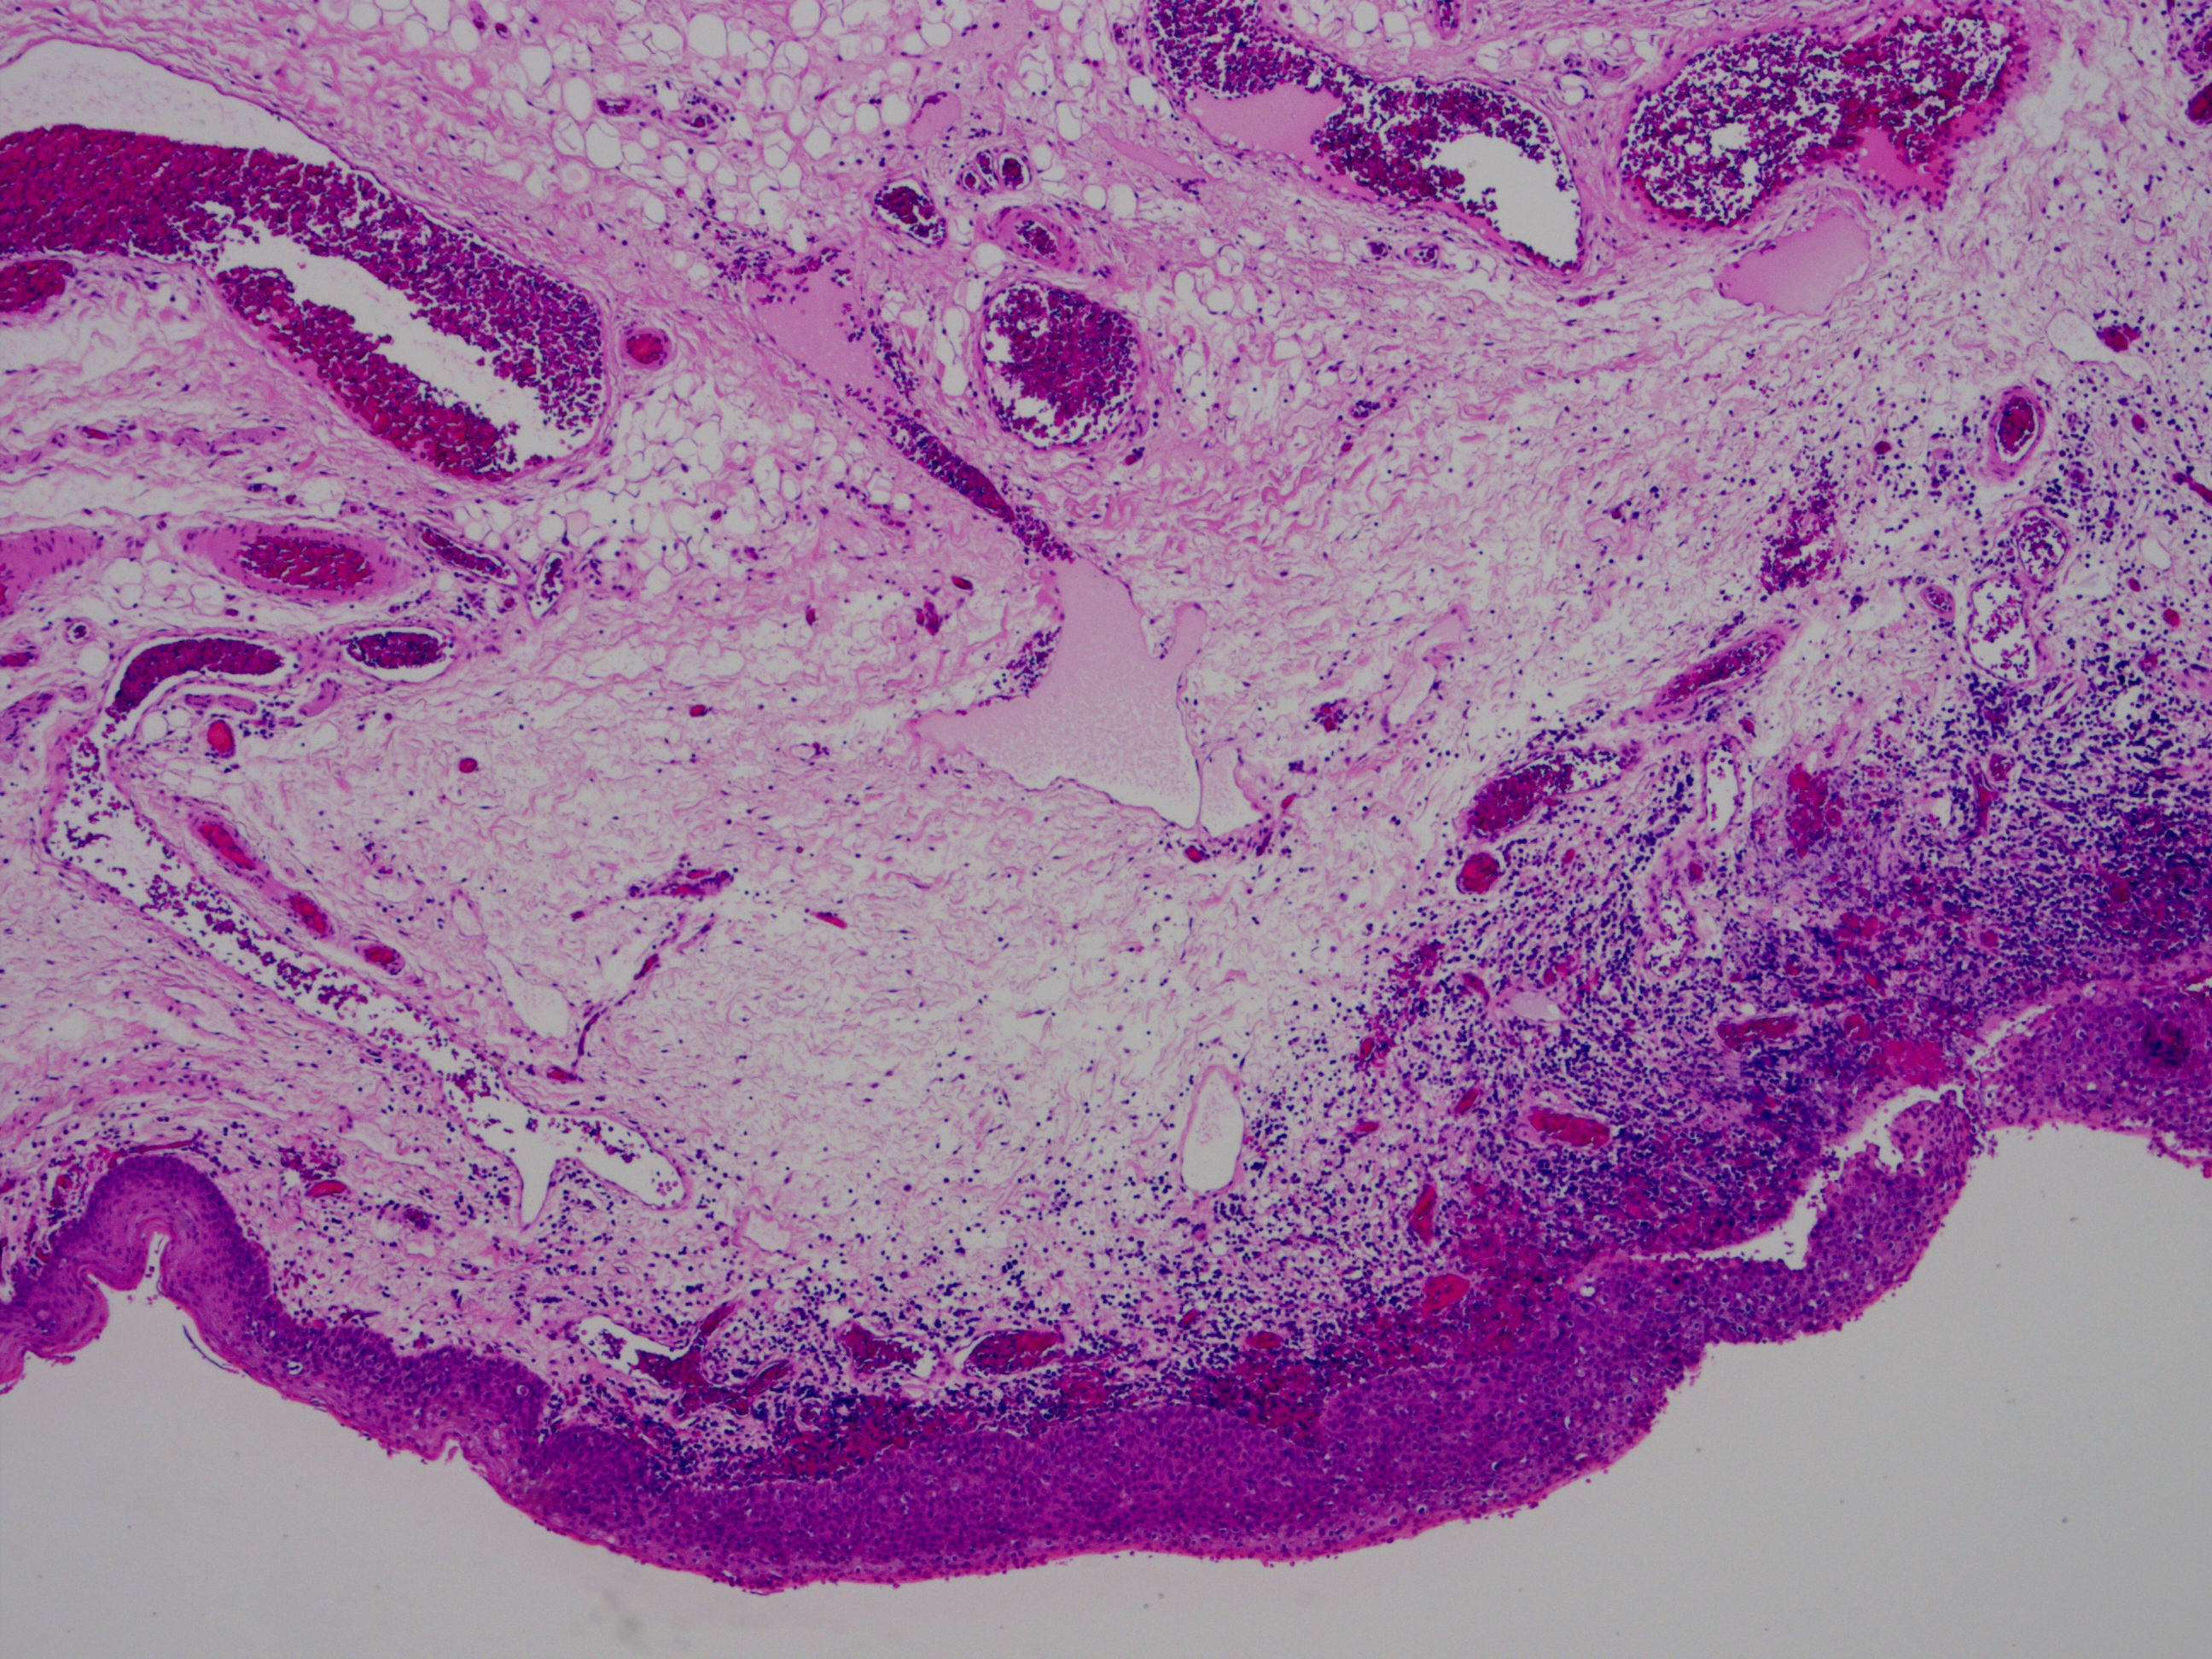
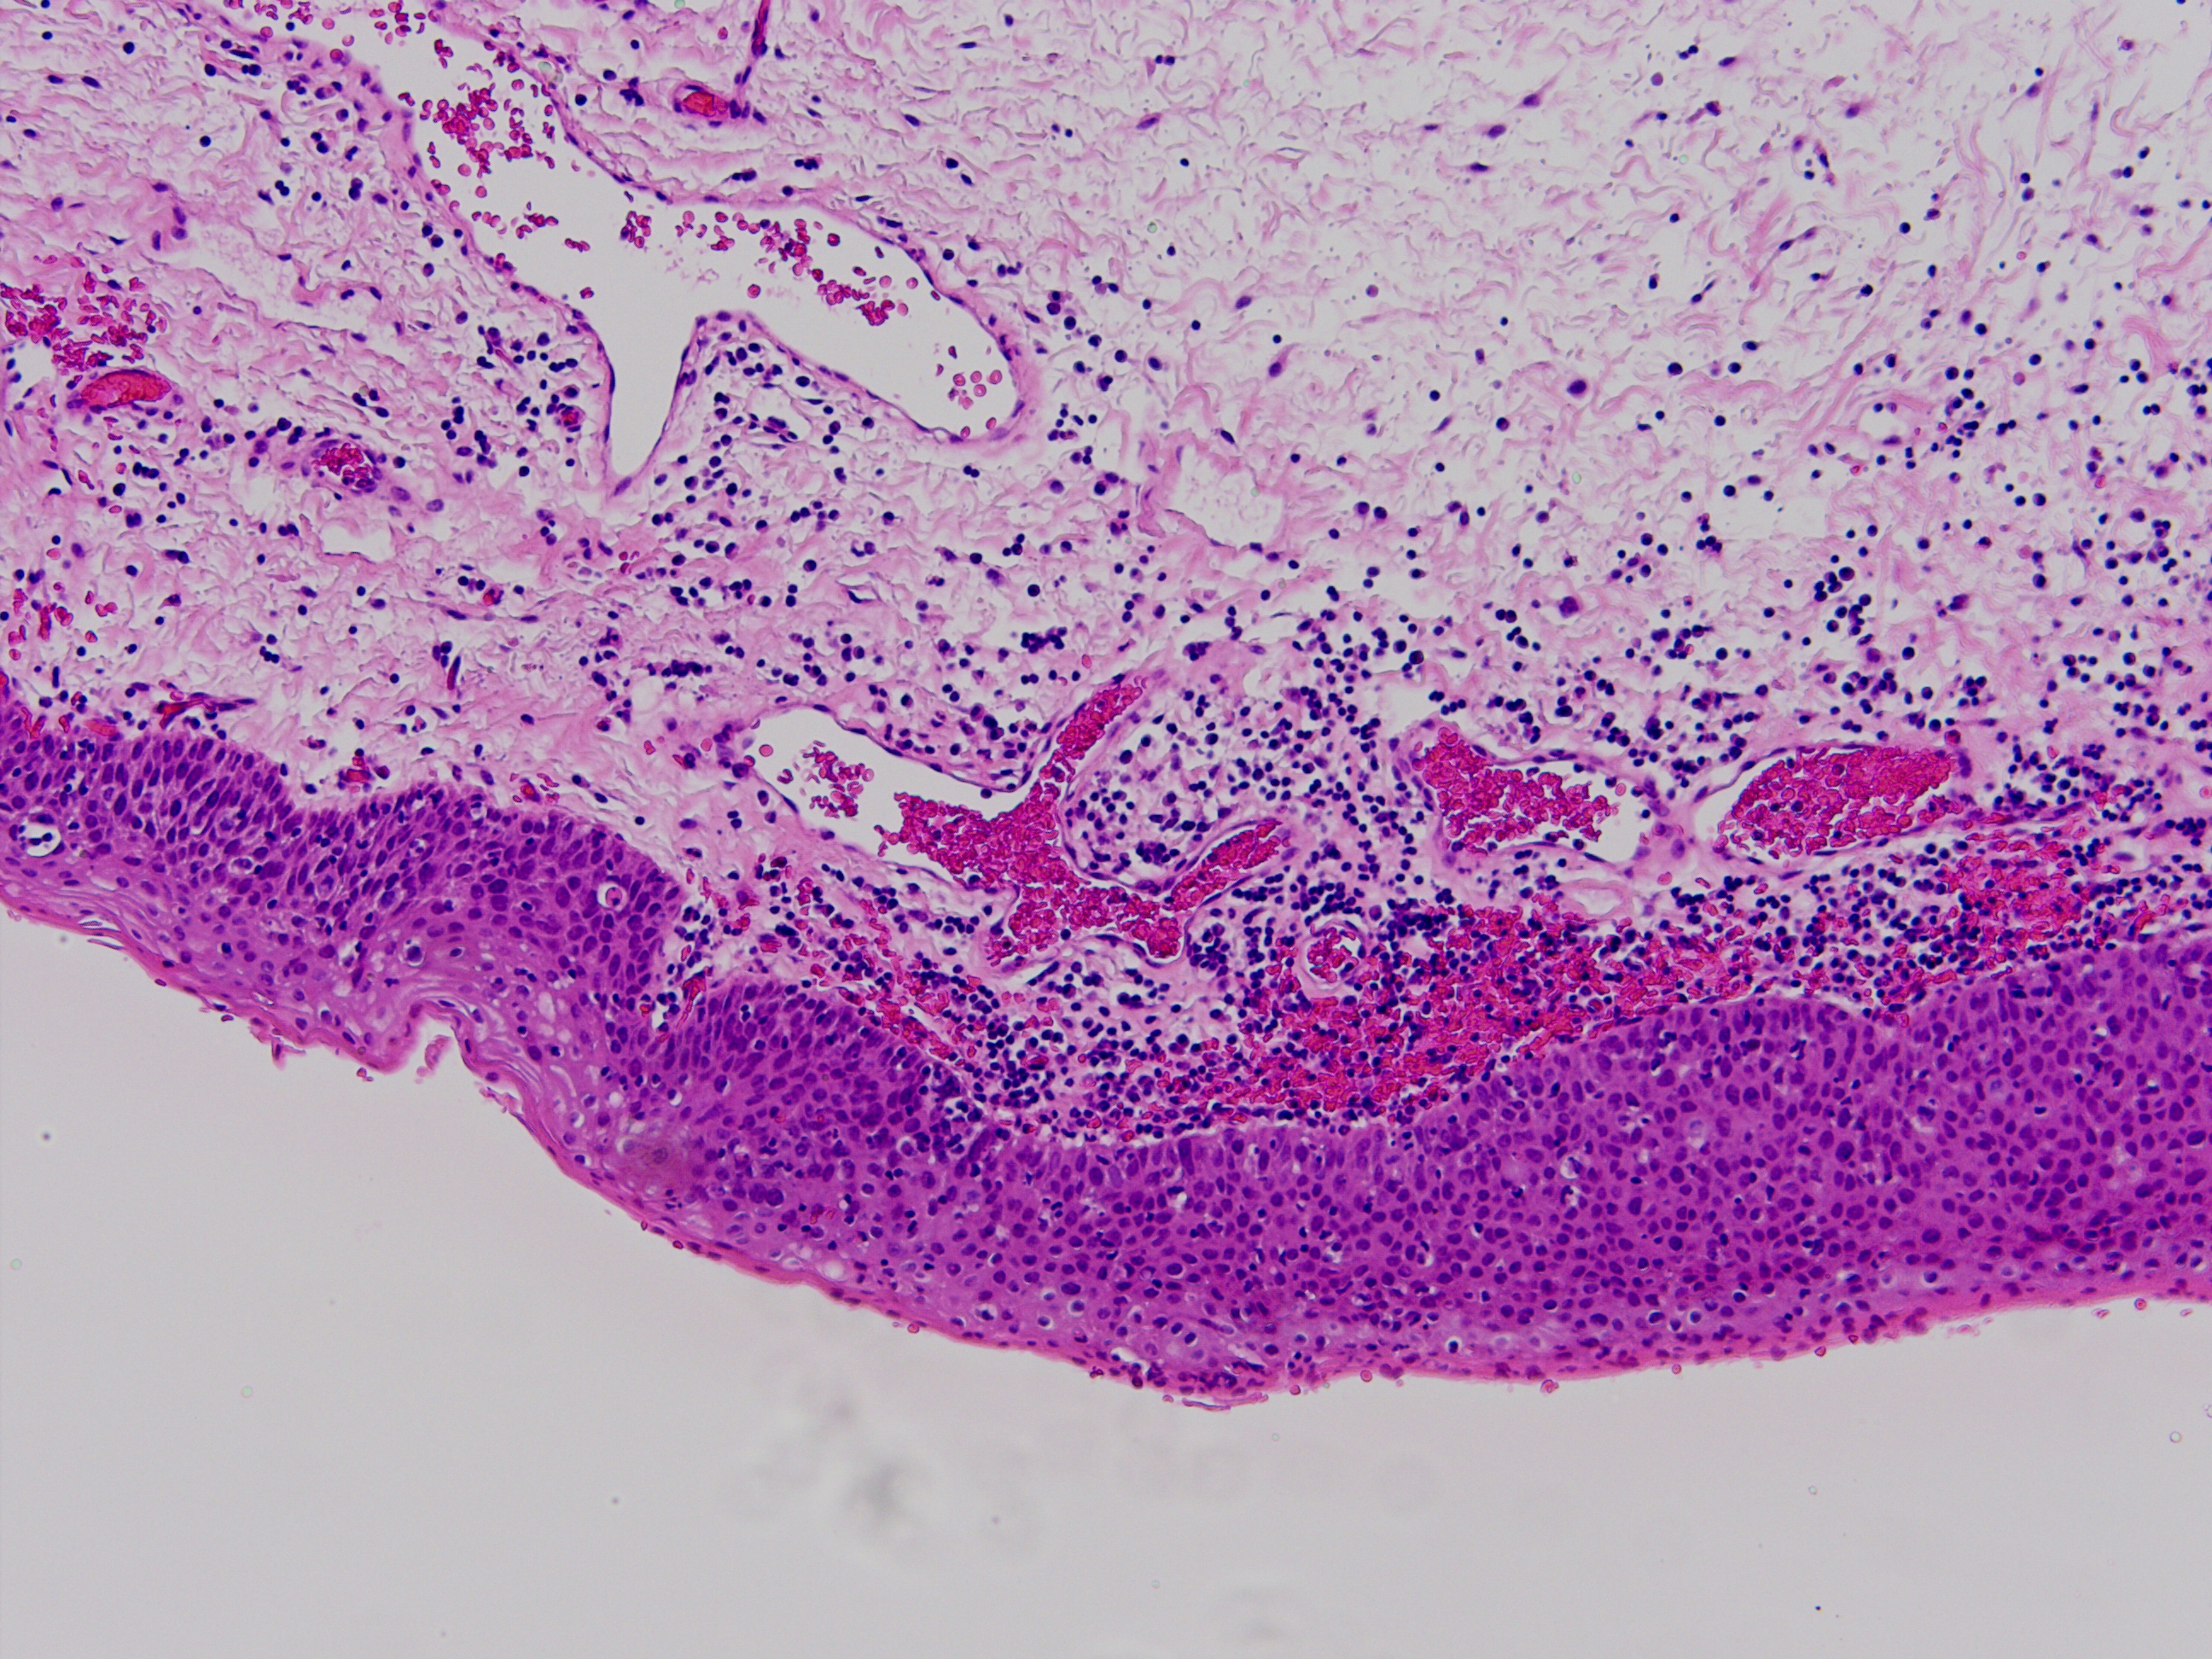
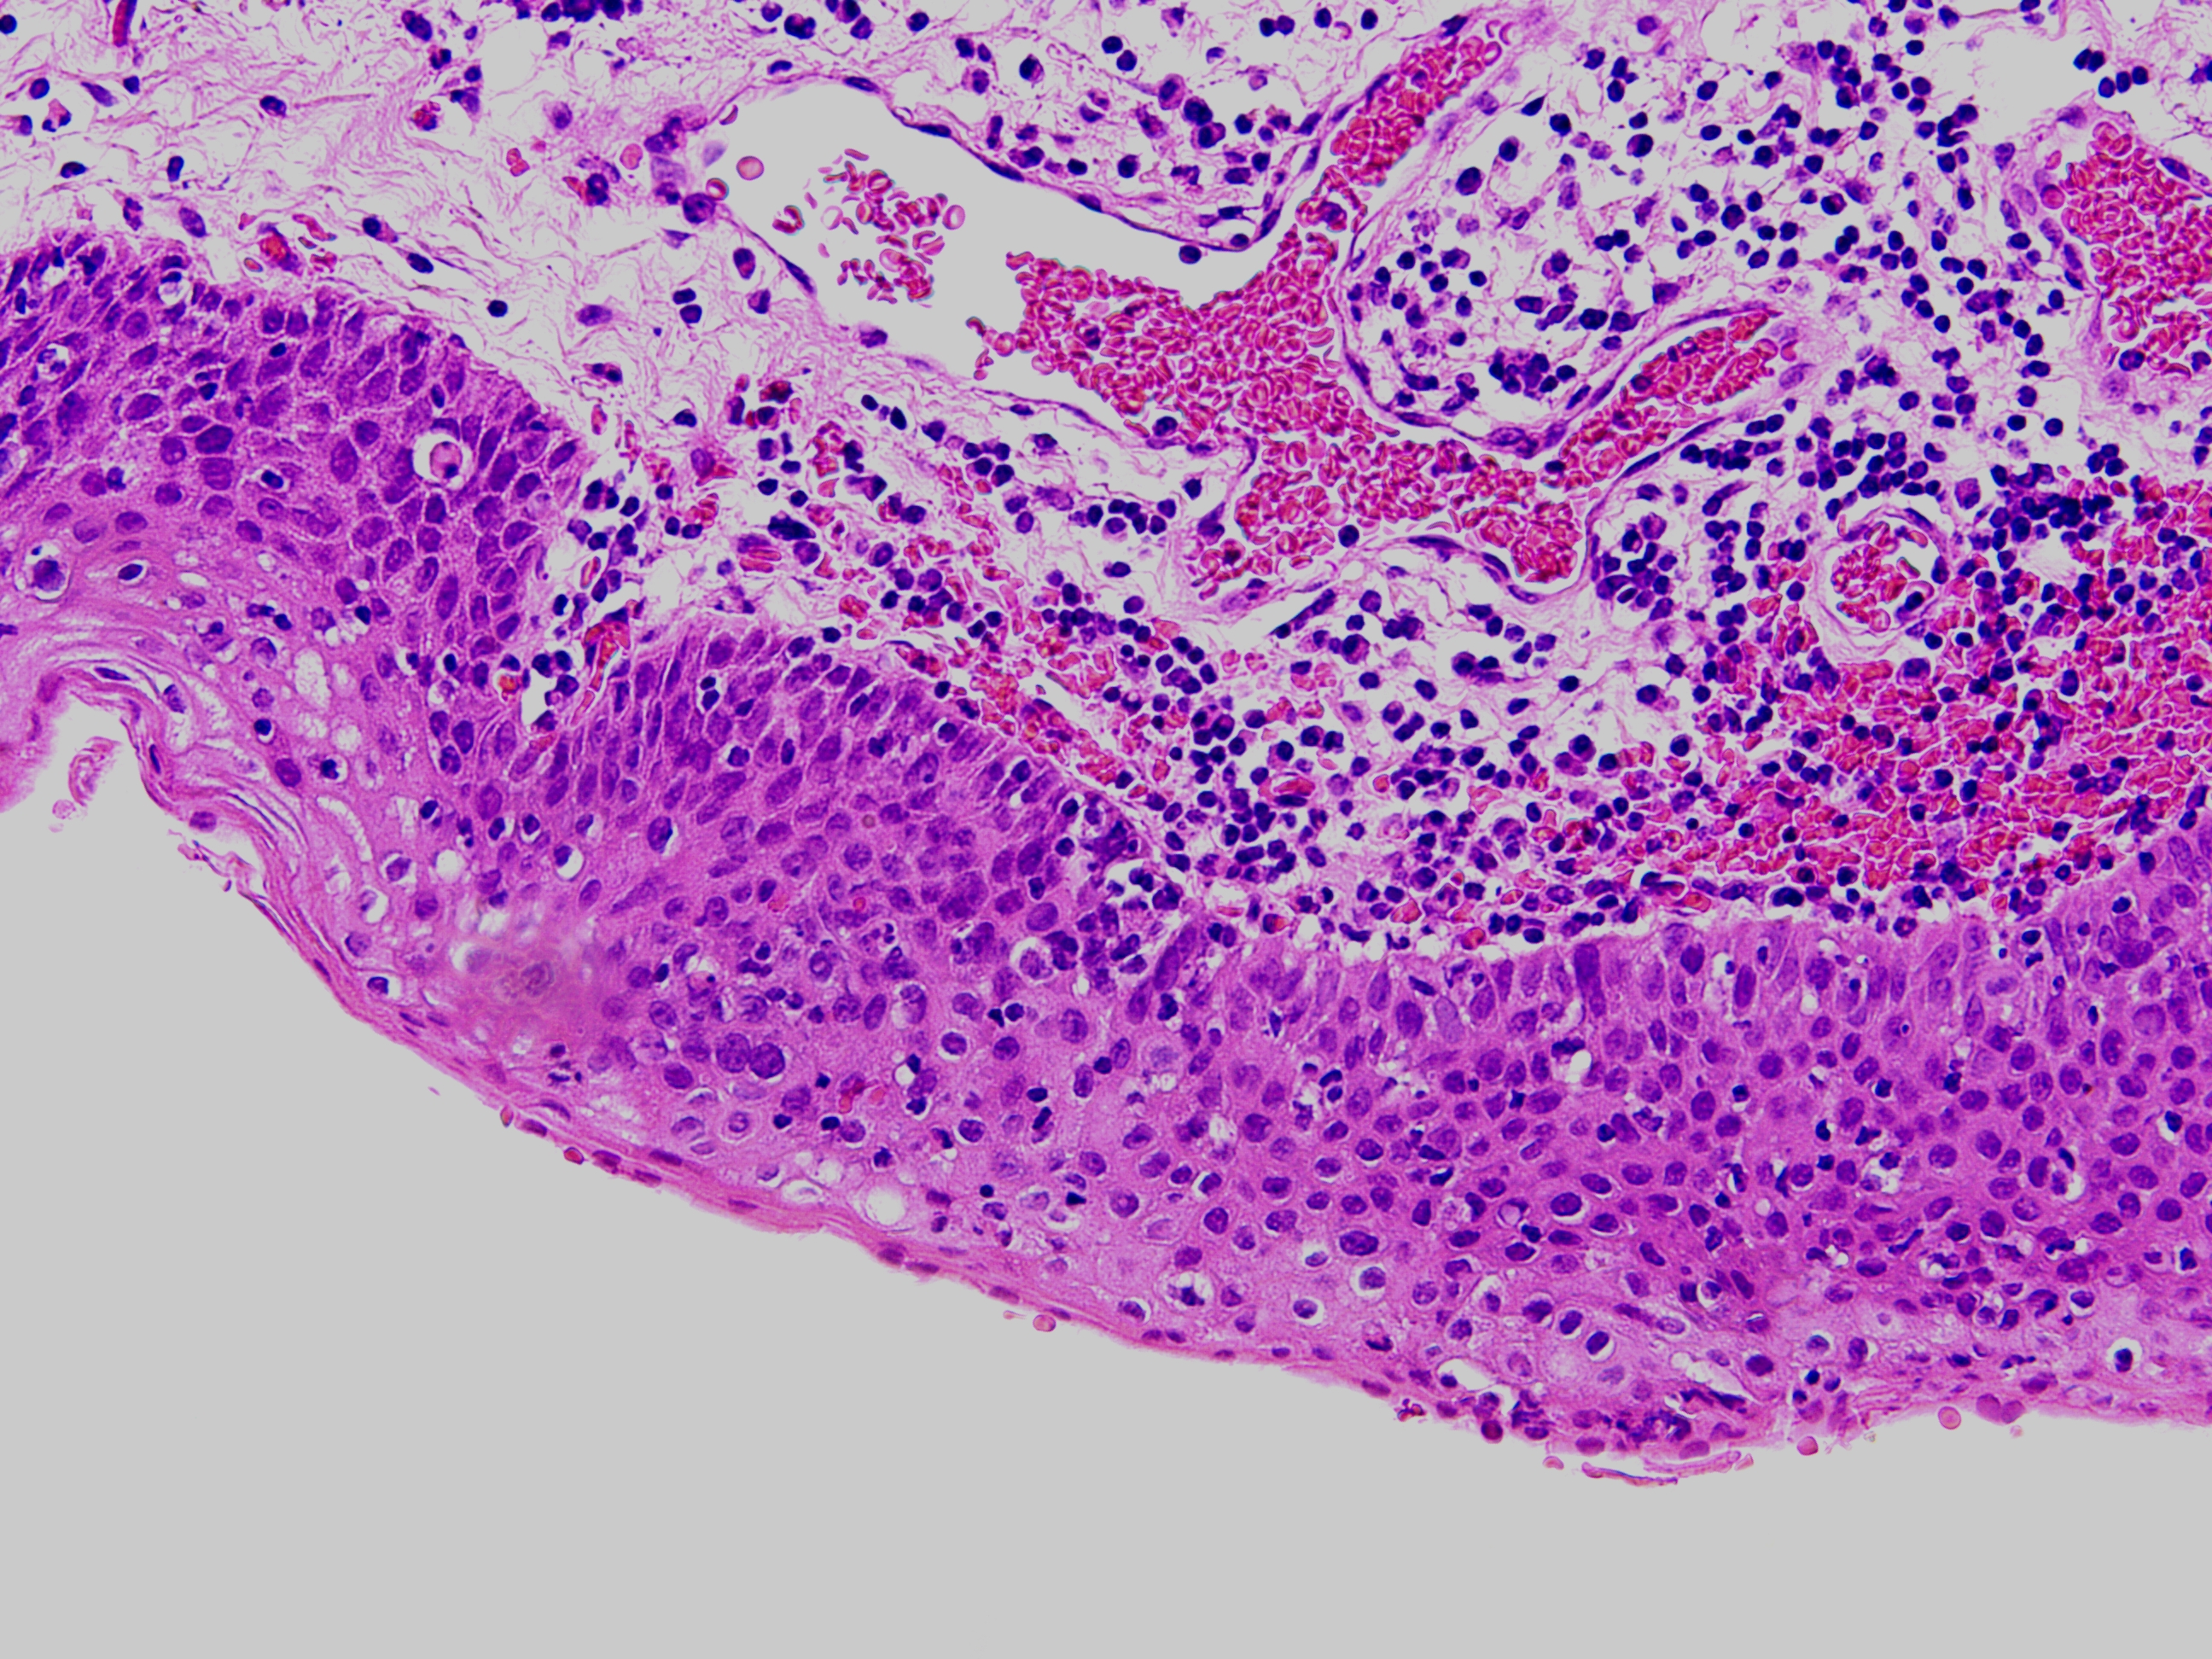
Formalin-fixed, paraffin-embedded tissue from the tongue, stained with H&E; three views of one area from part of the surgical specimen using 4x, 10x and 20x objectives, in that order.
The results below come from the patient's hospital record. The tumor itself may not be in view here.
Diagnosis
Squamous cell carcinoma.